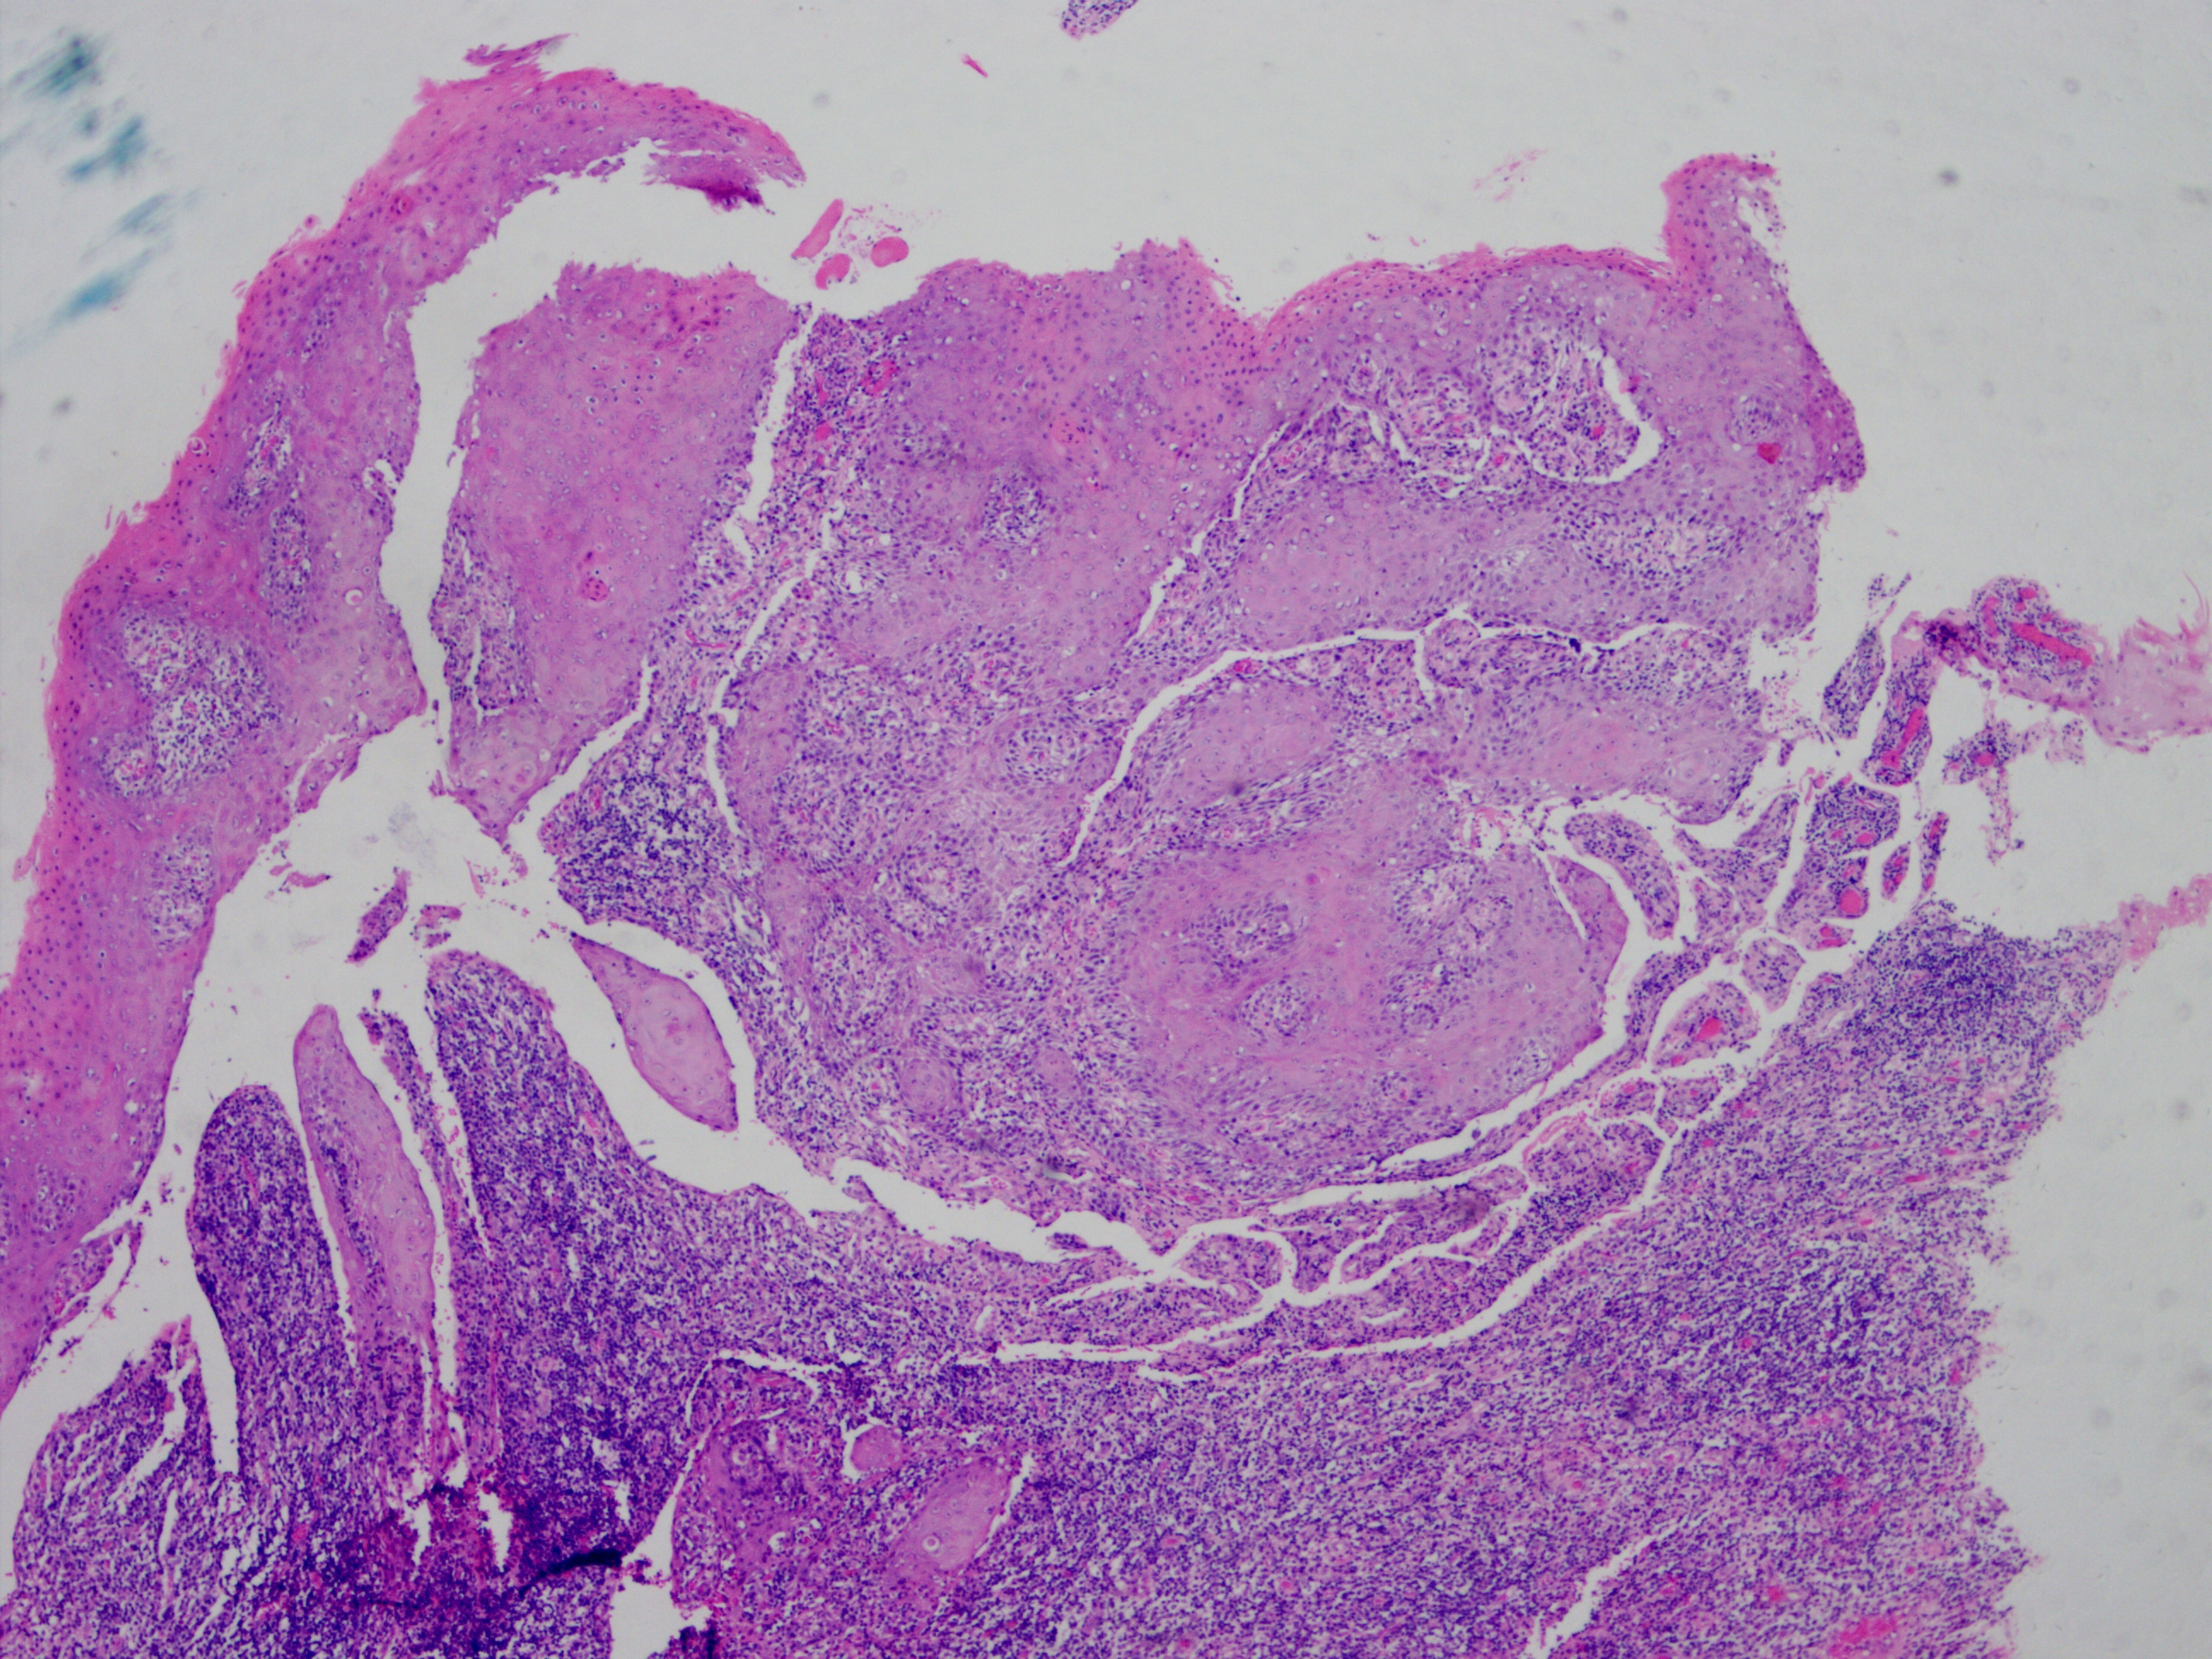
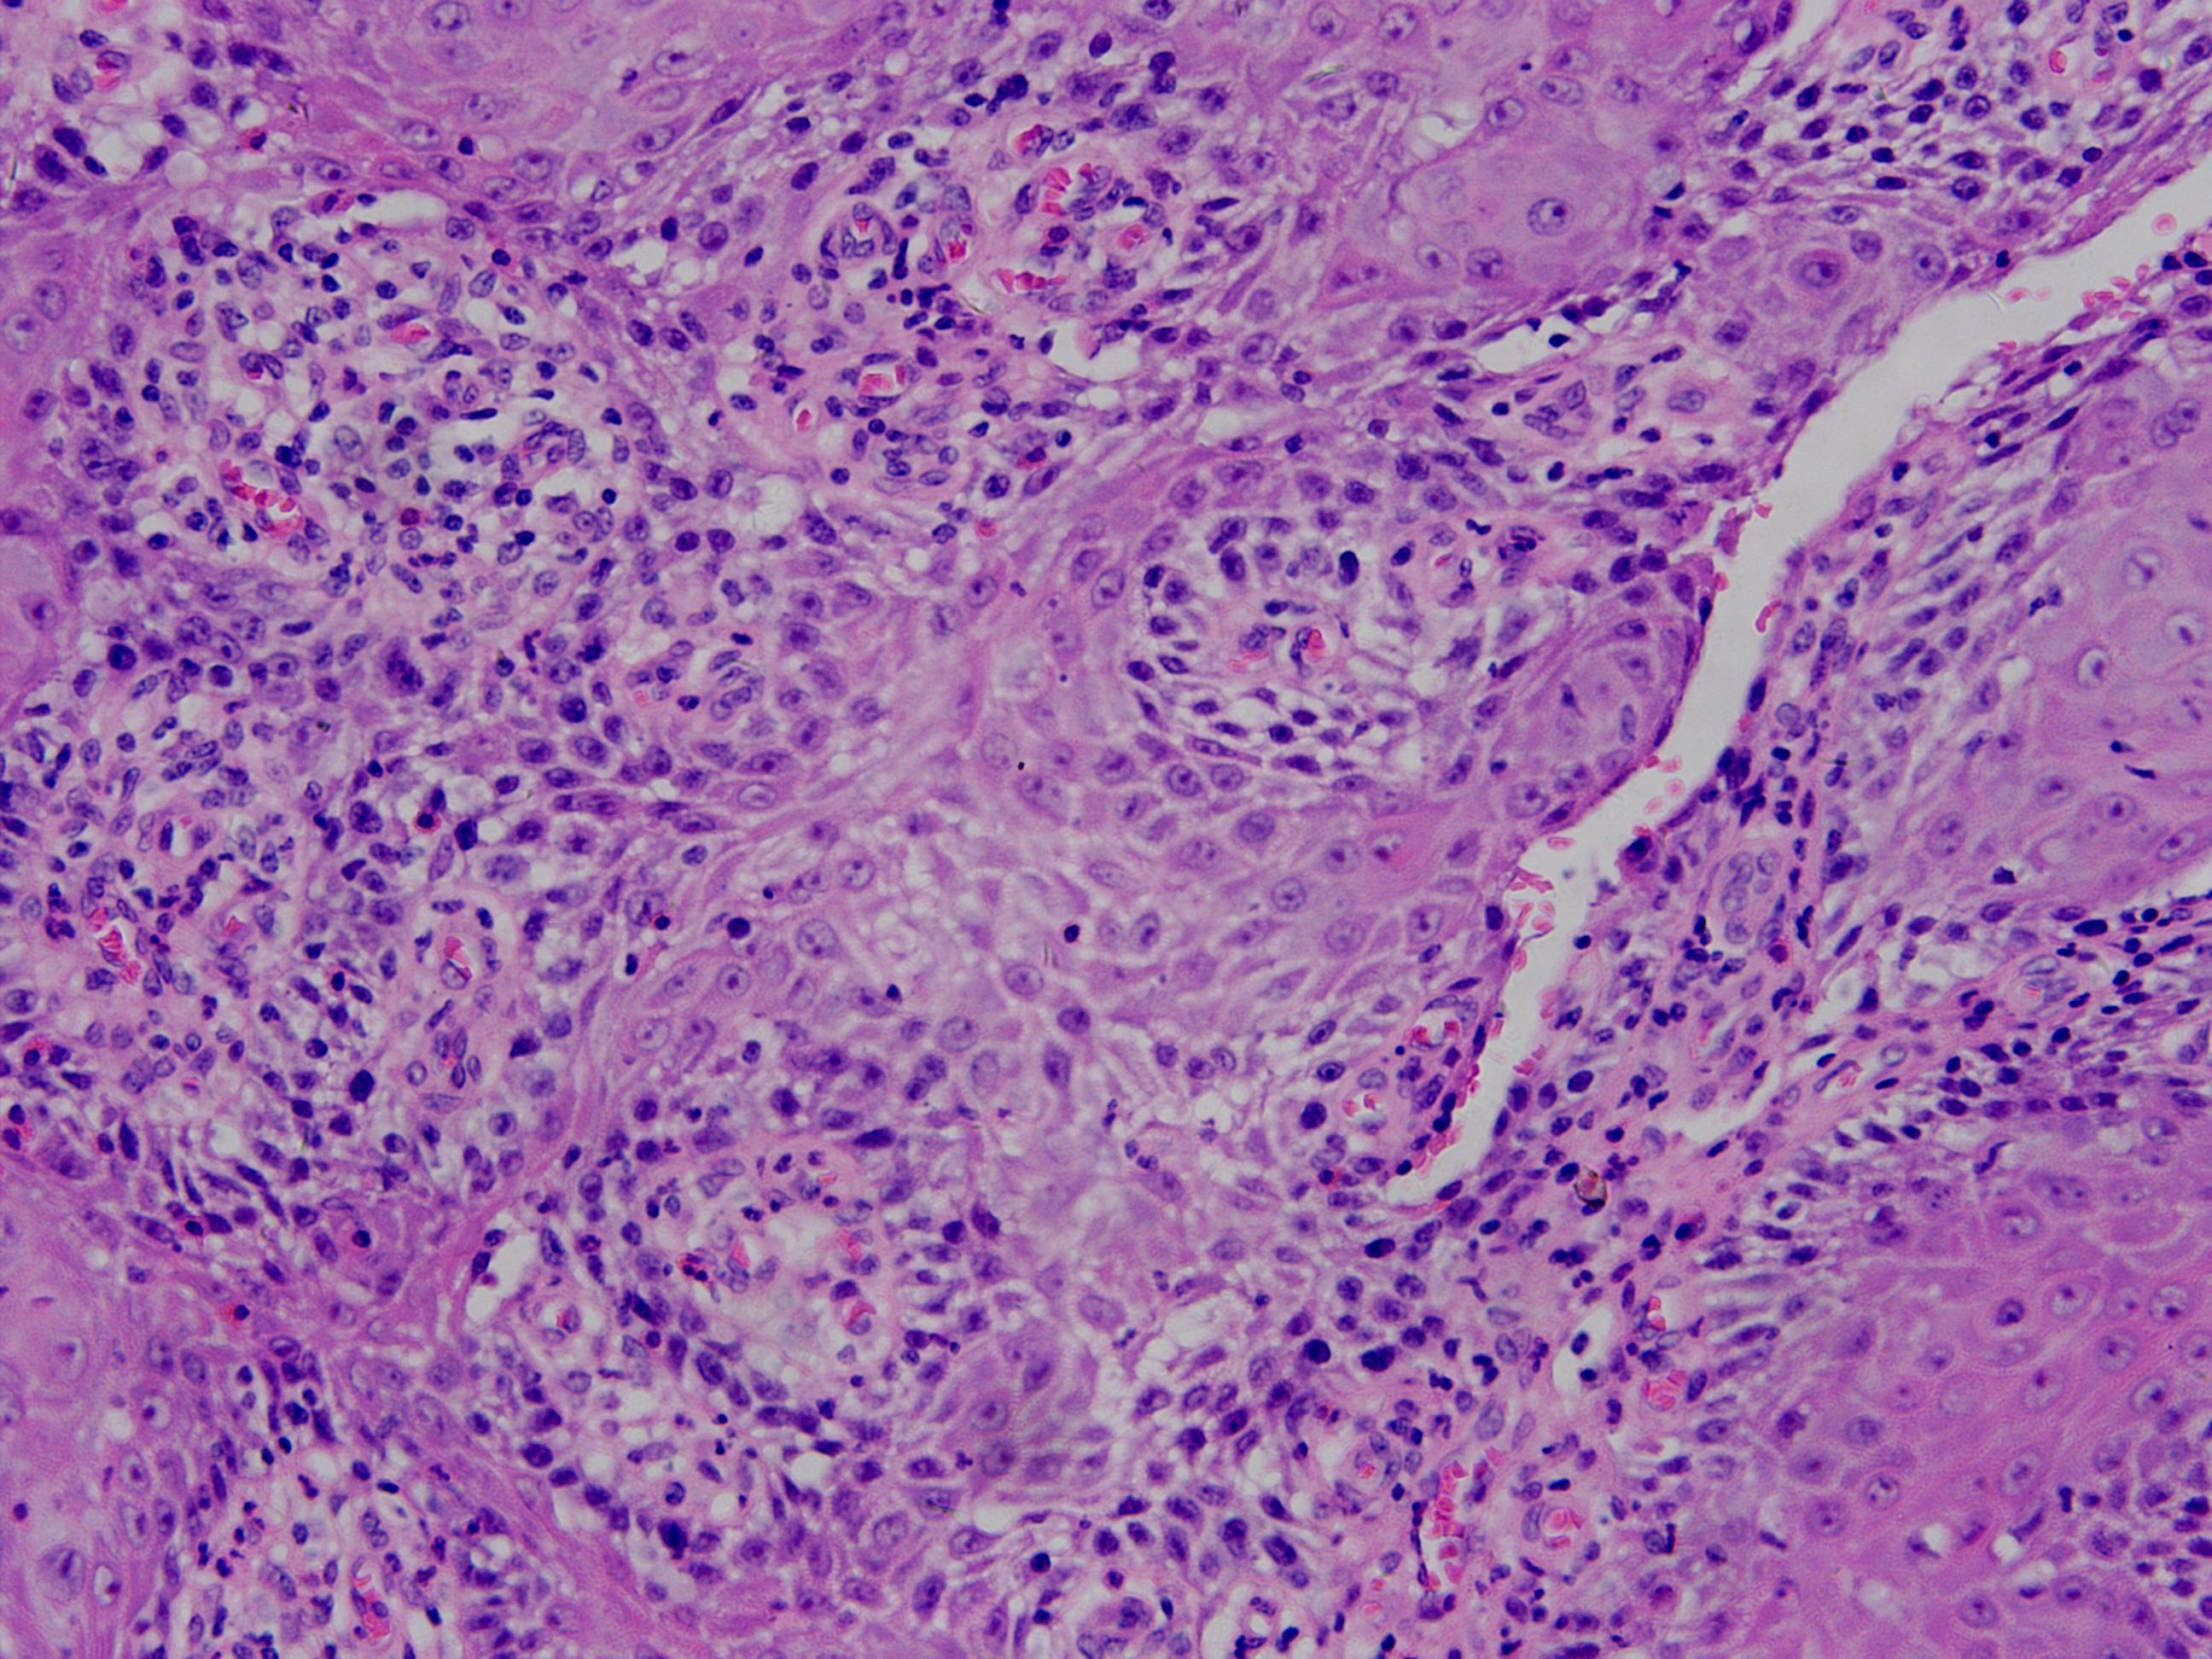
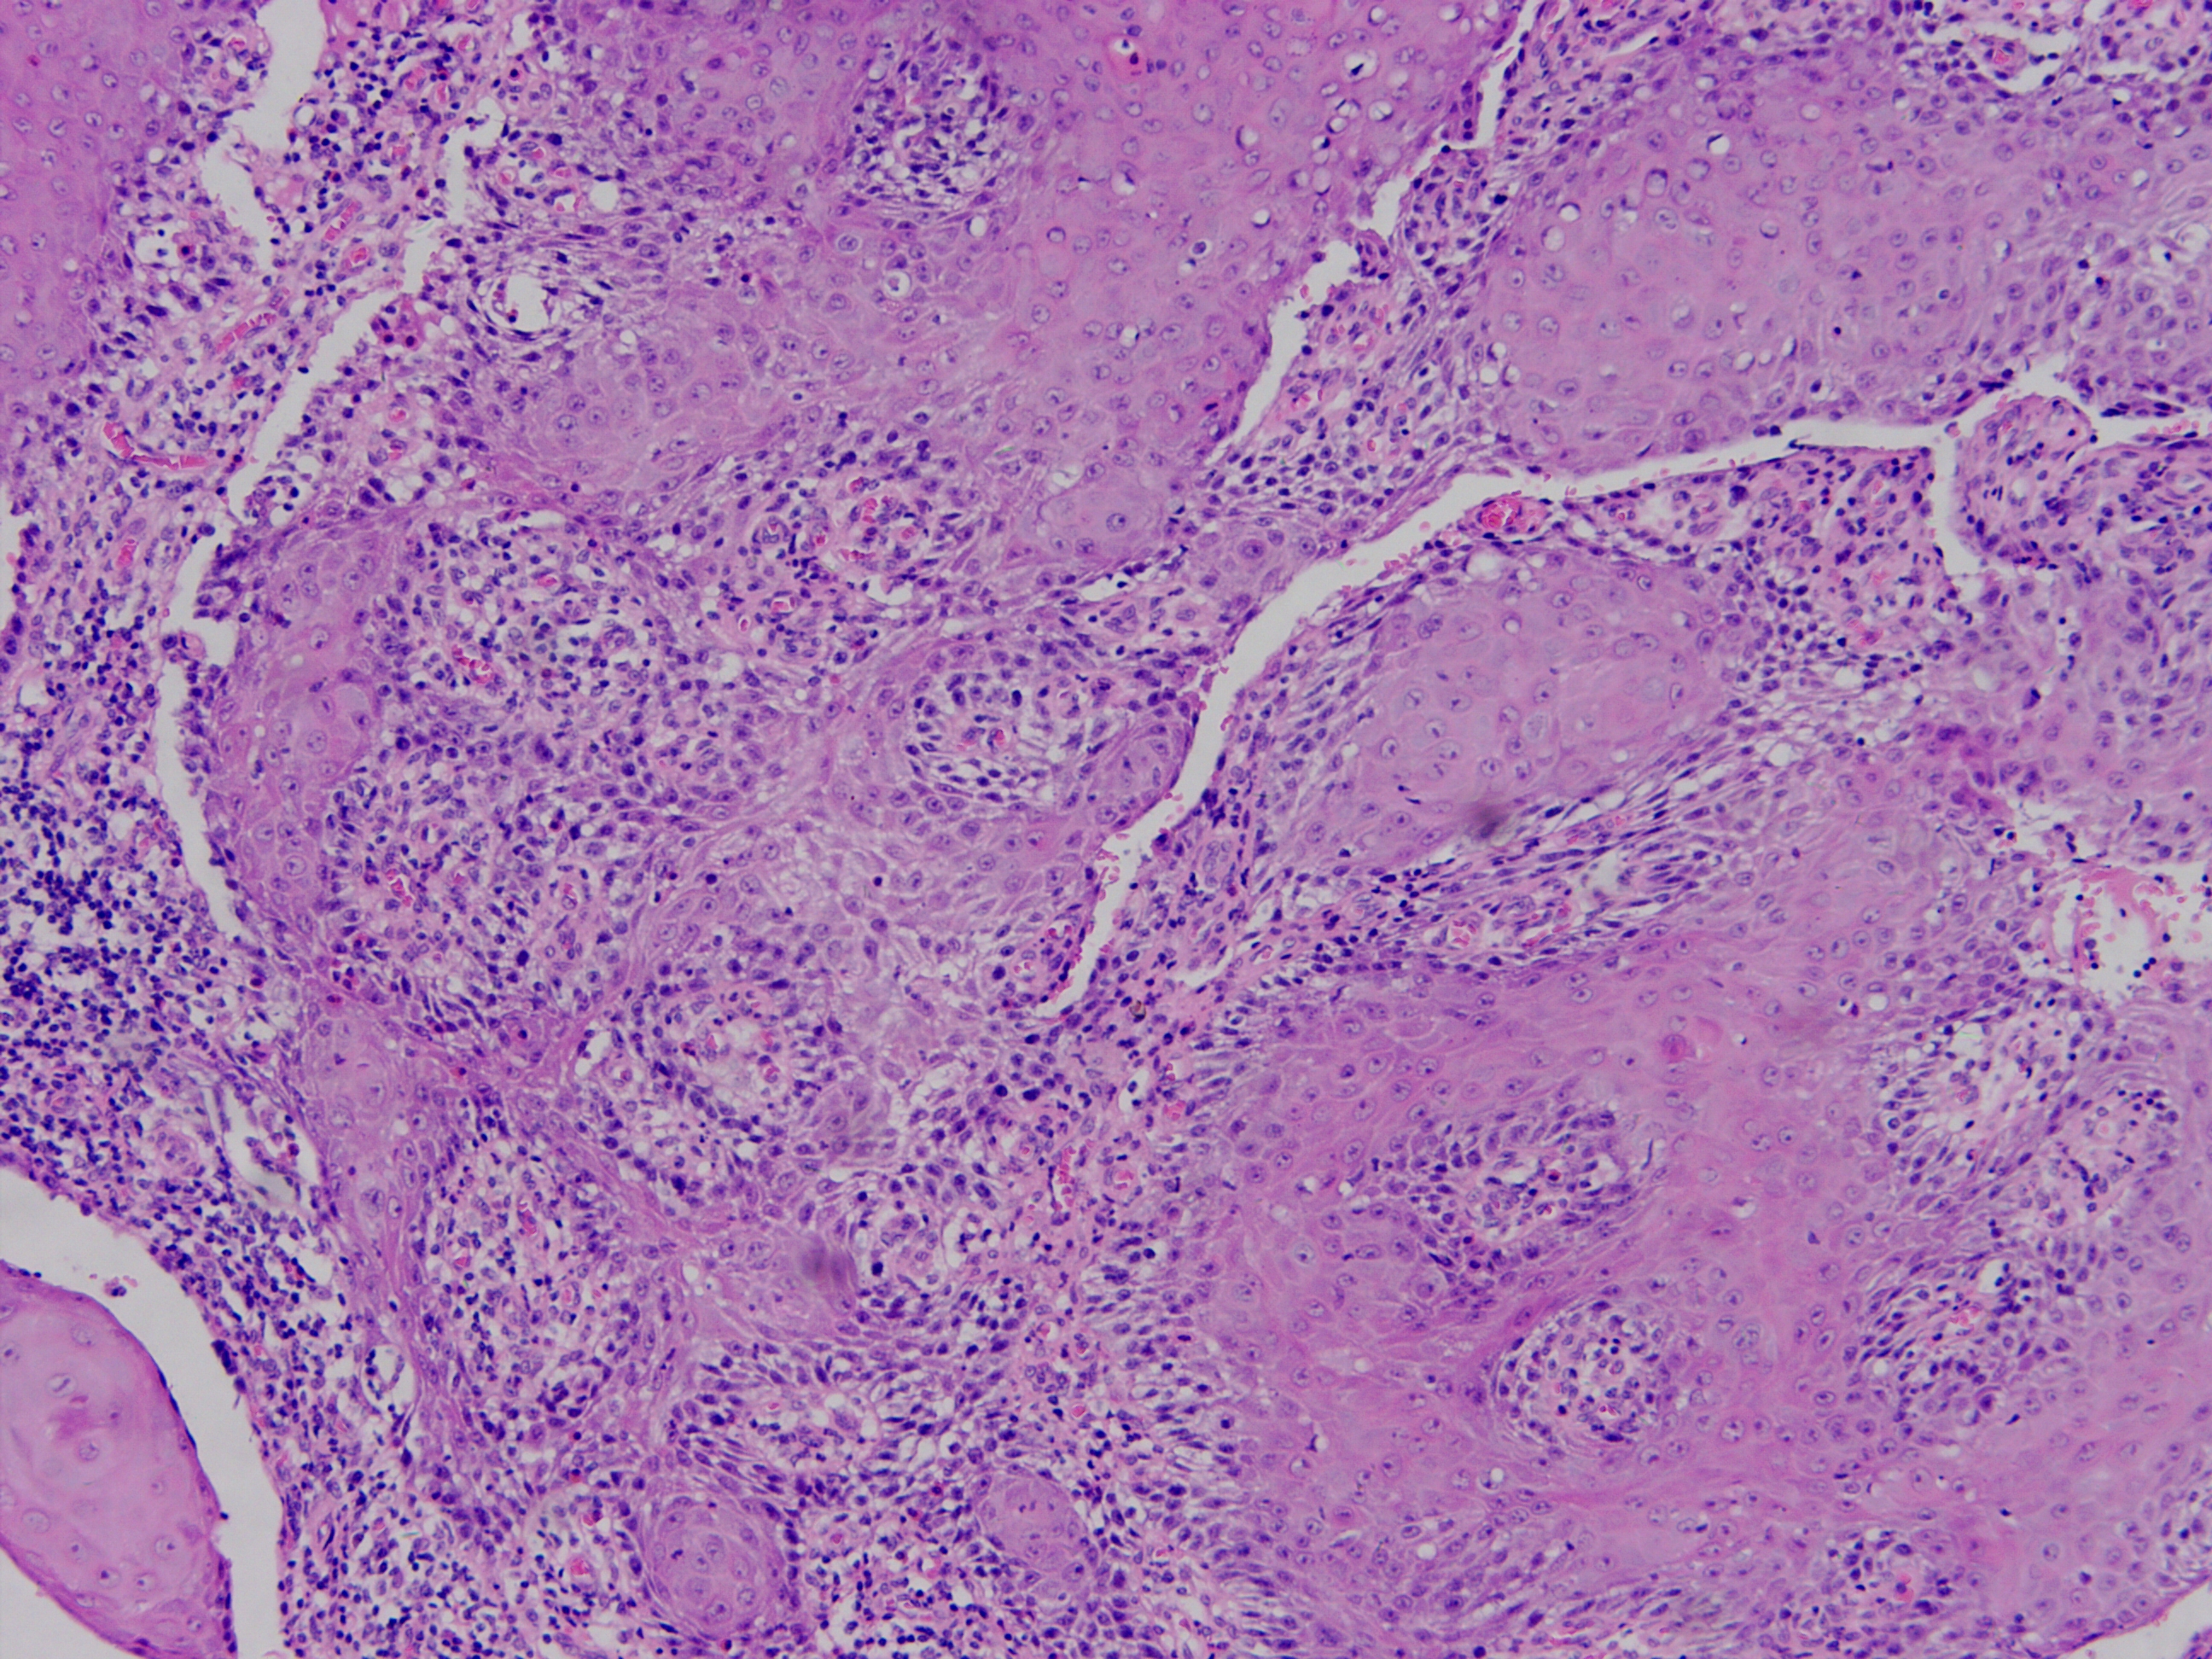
Light microscopy, hematoxylin and eosin stain, tissue from the inner cheek. In view is the tumor at ×40, ×200 and ×100, in that order.
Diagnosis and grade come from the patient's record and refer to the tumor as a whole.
{"diagnosis": "oral squamous cell carcinoma", "differentiation": "well differentiated"}